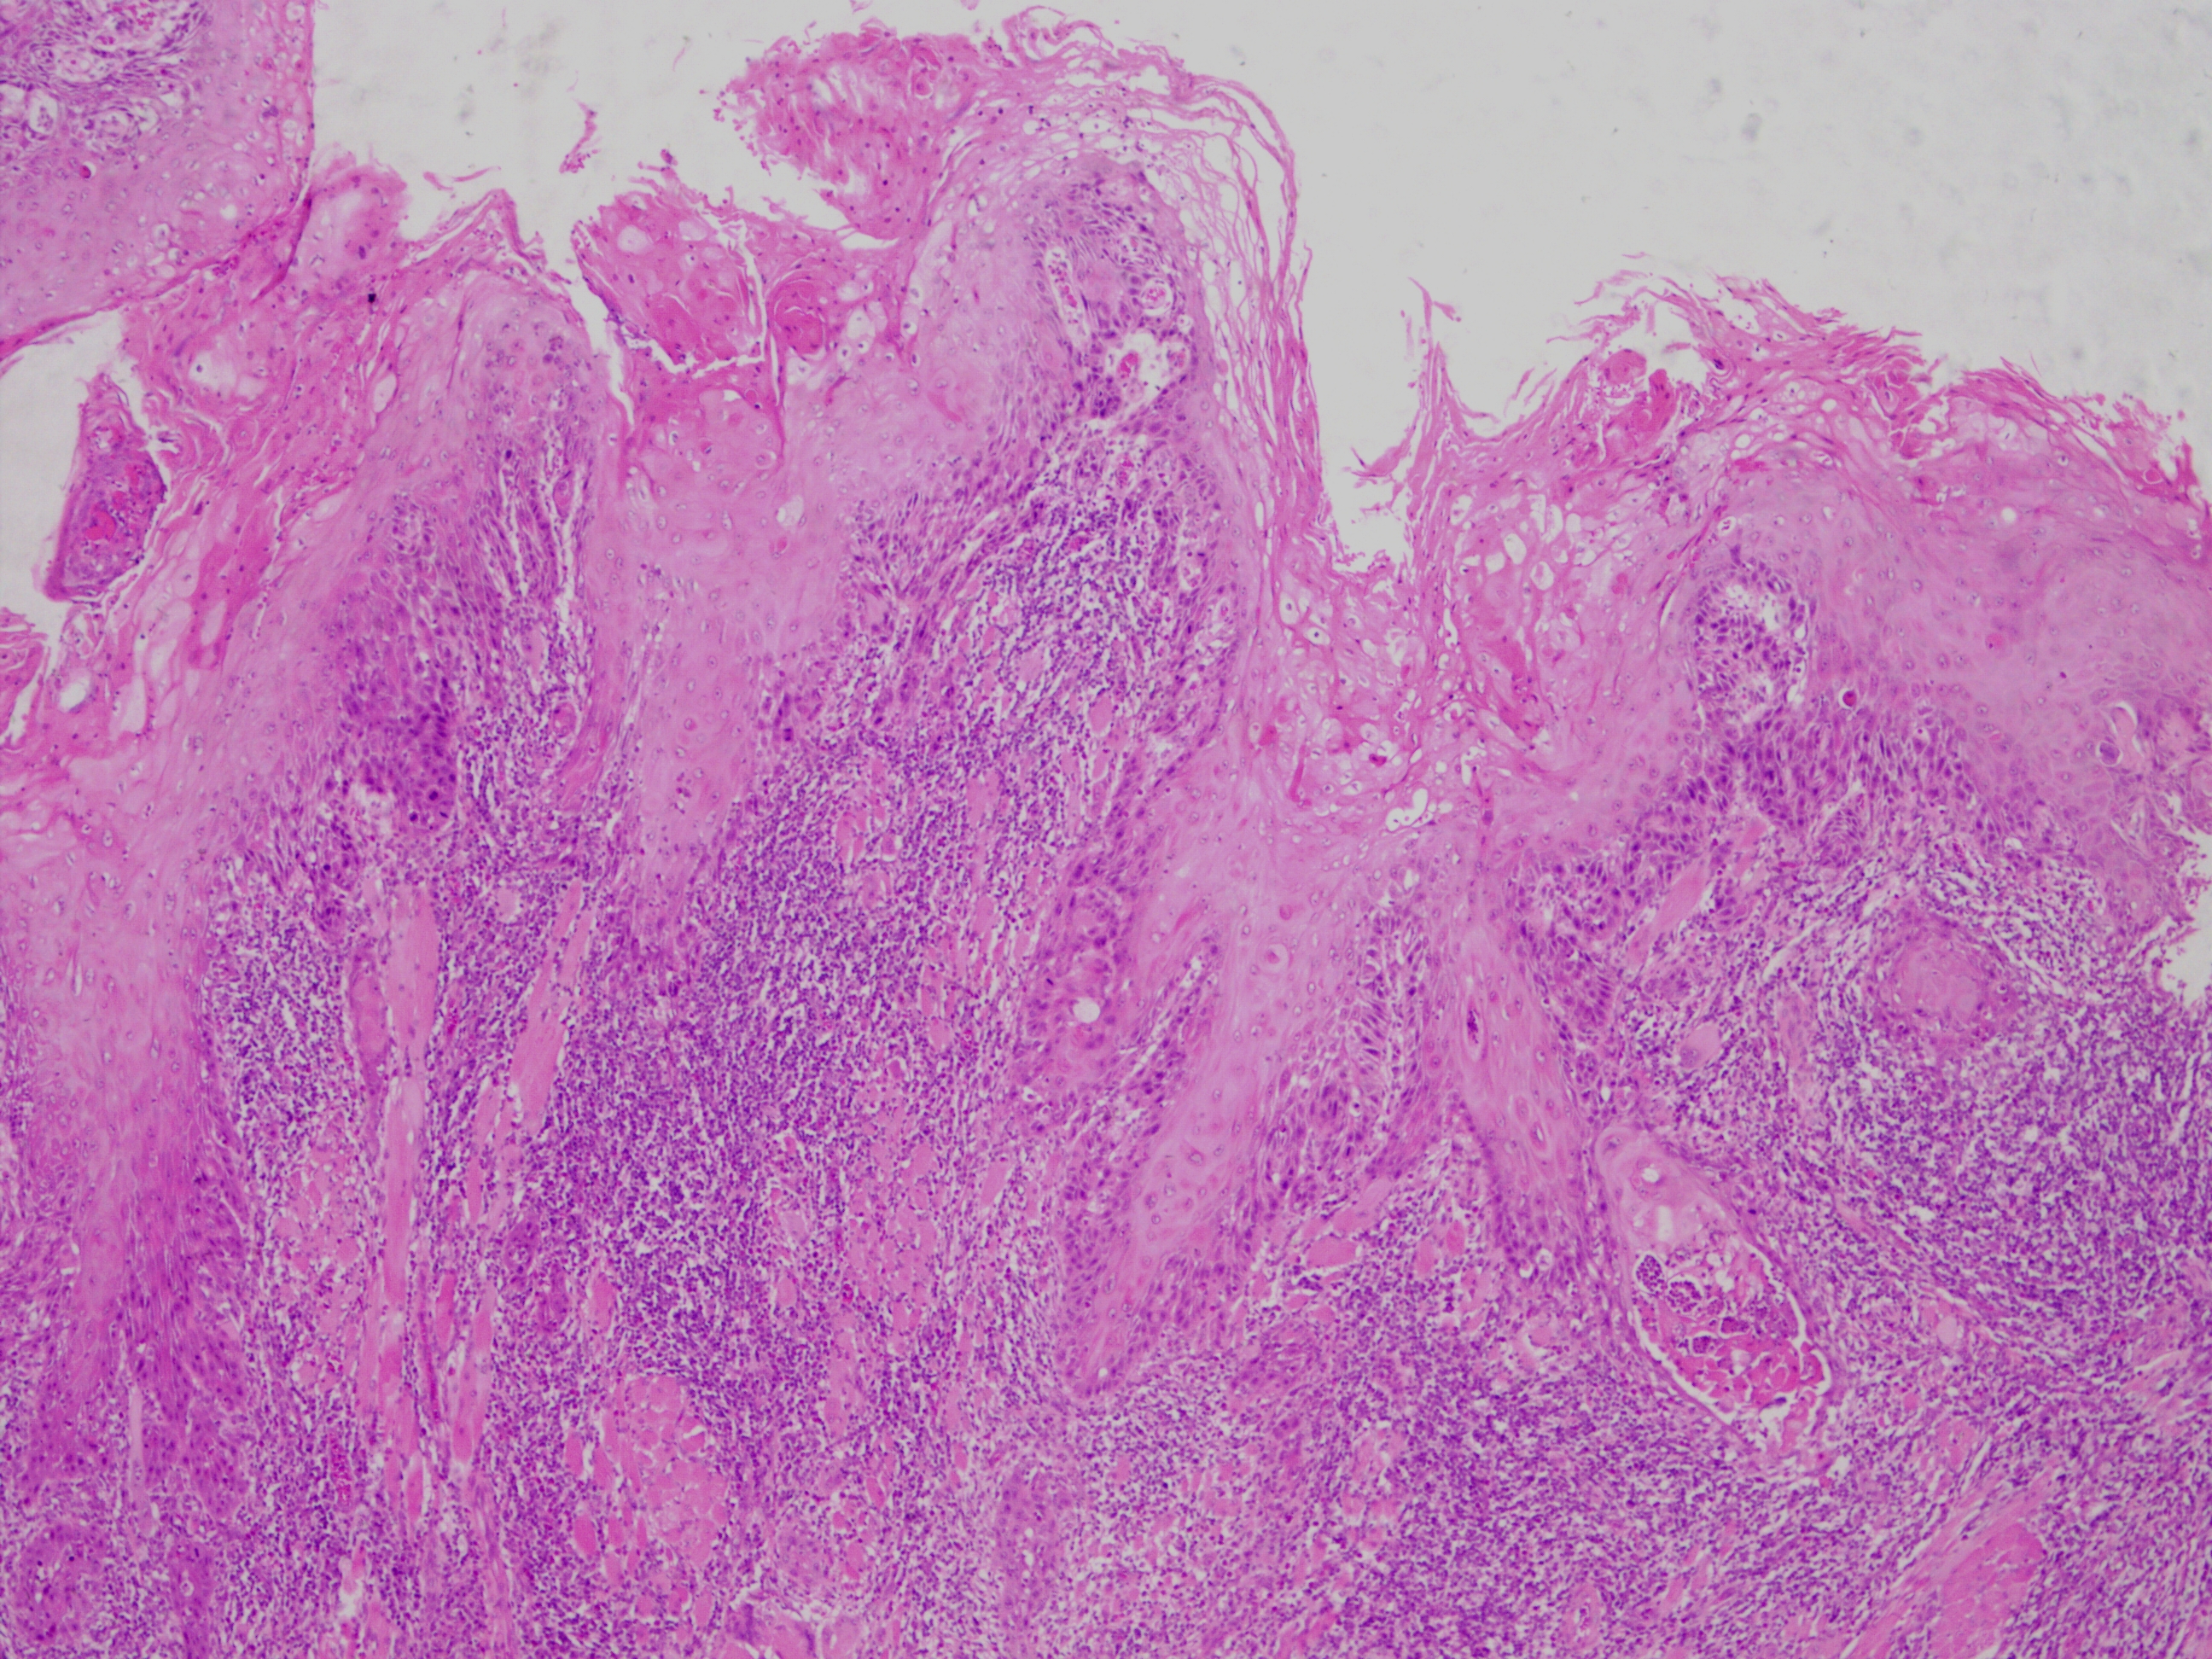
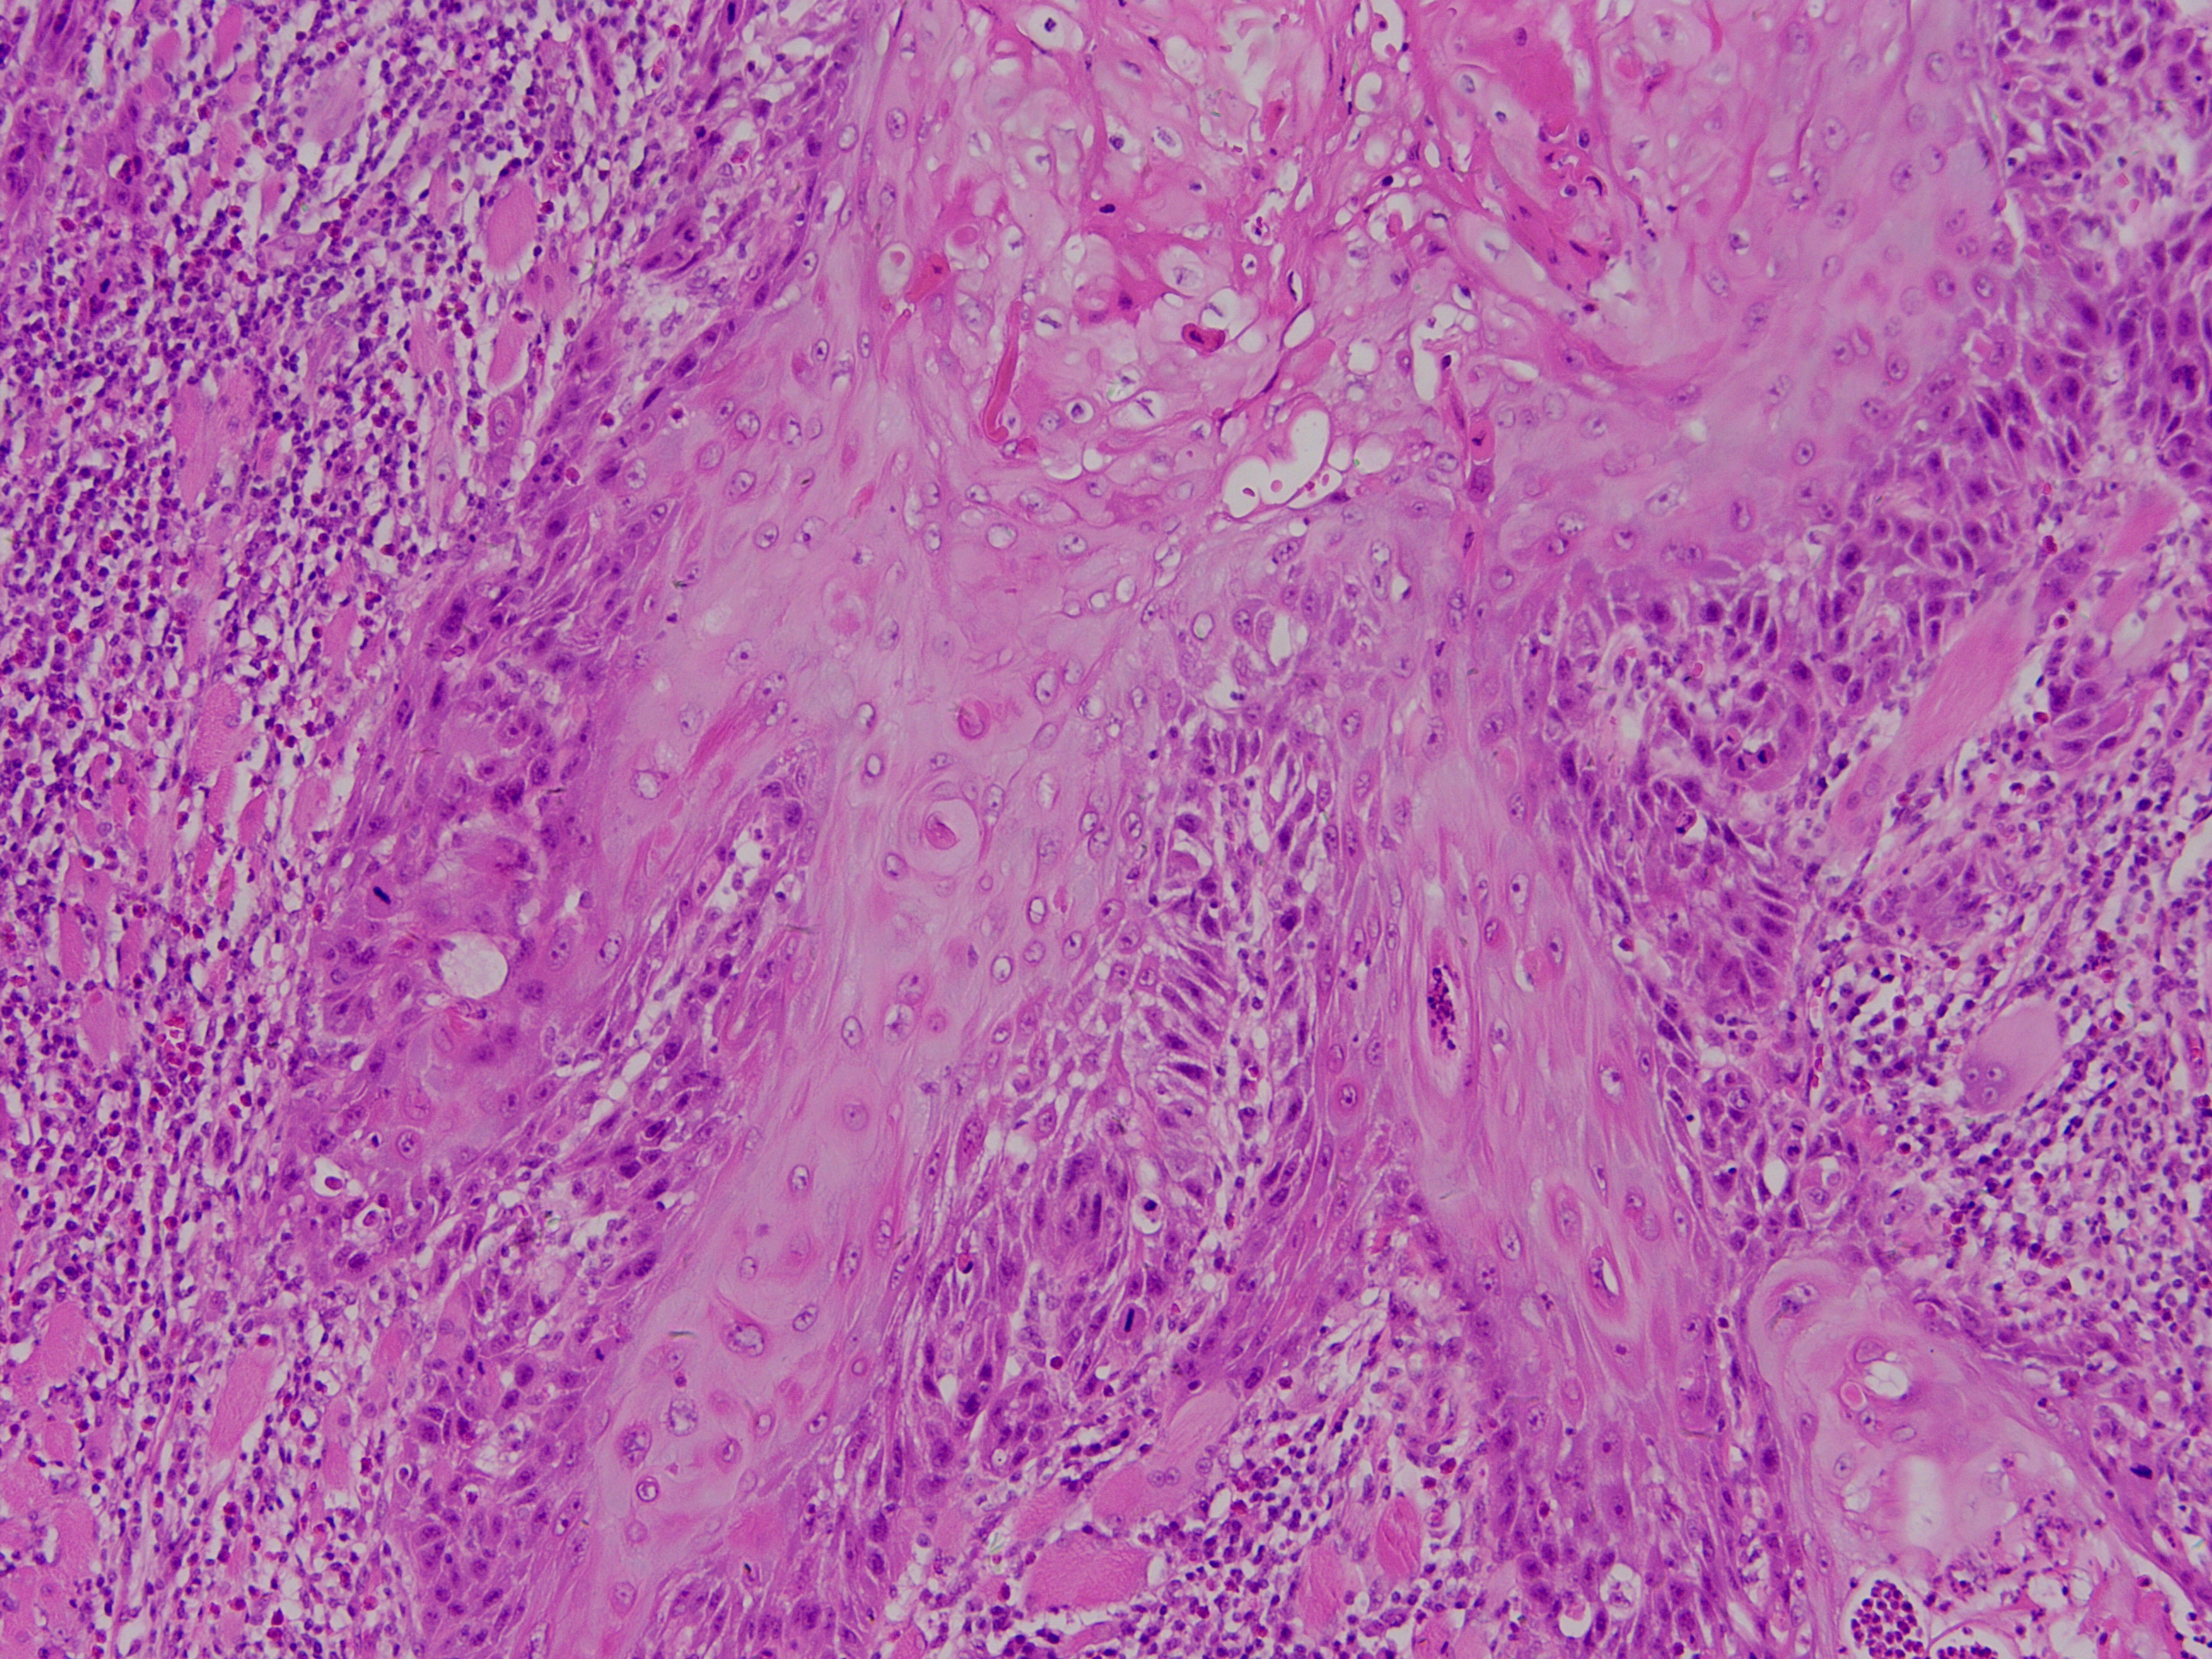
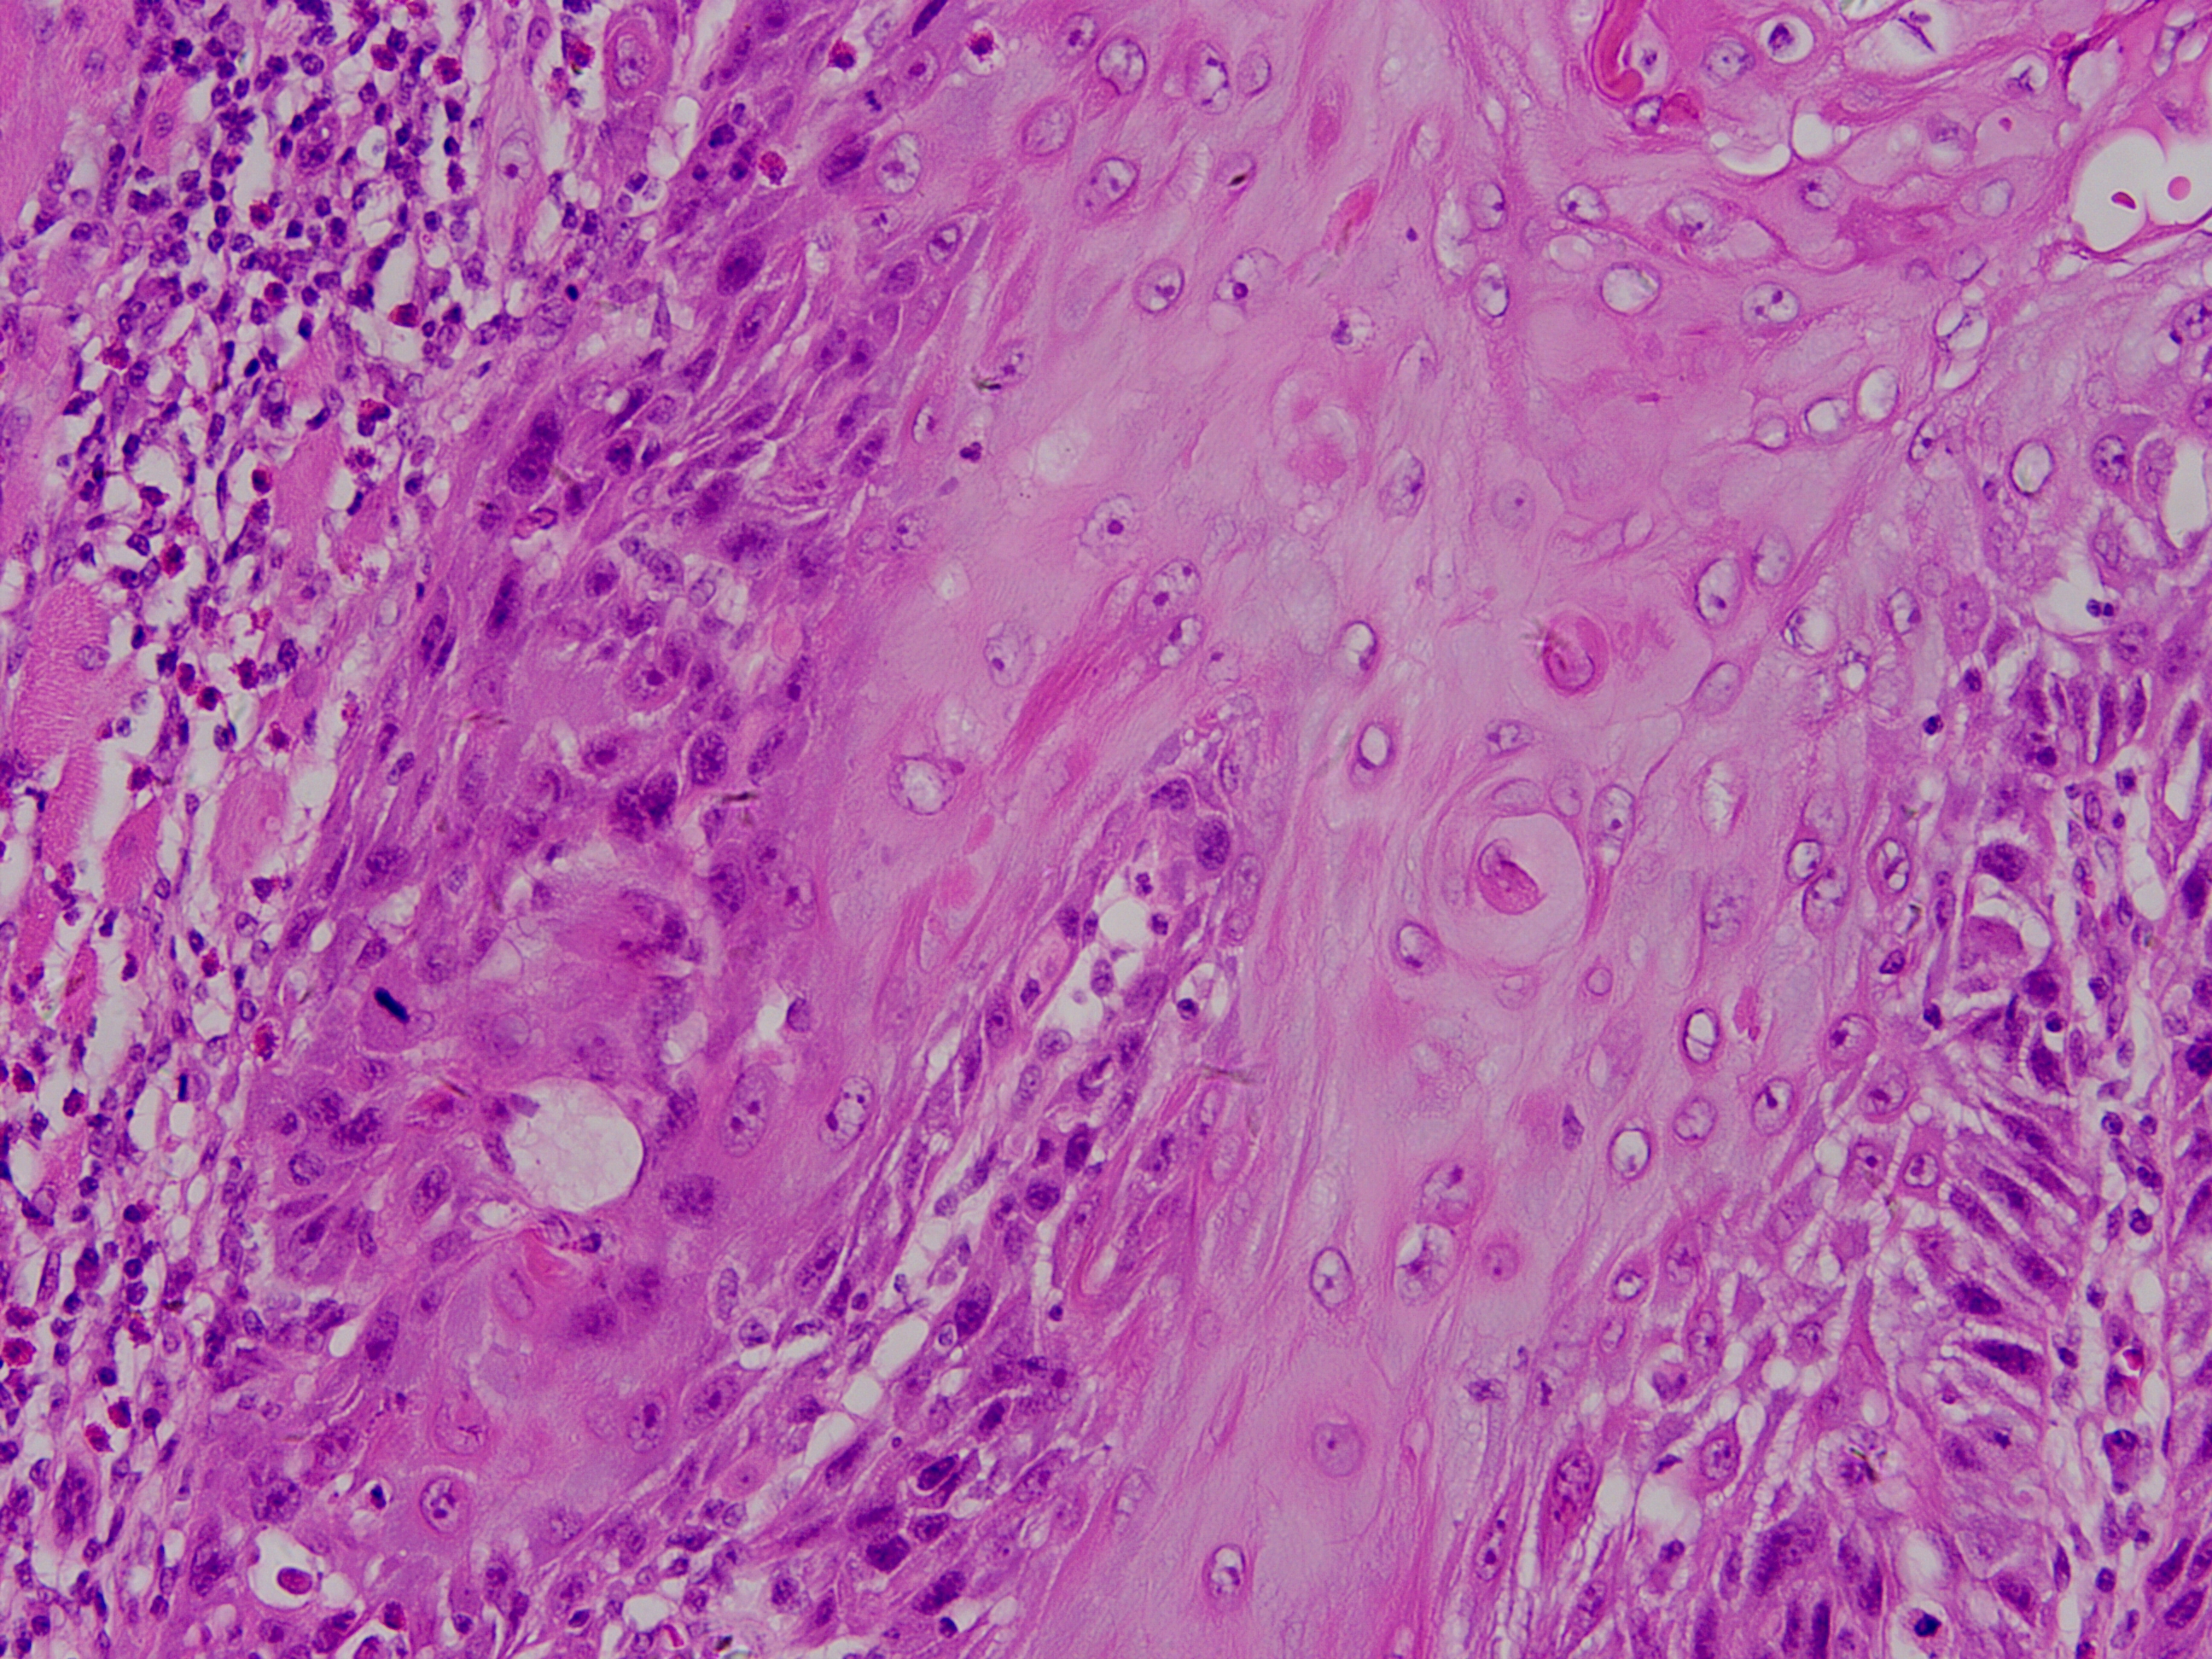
H&E section from the tongue showing the tumor core with objectives of 4×, 10× and 20×, in that order.
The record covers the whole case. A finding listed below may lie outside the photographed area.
The patient's tumor was reported as well differentiated oral squamous cell carcinoma. There is no record of perineural invasion, vascular invasion or lymph node metastasis. The surgical margin was clear of tumor.